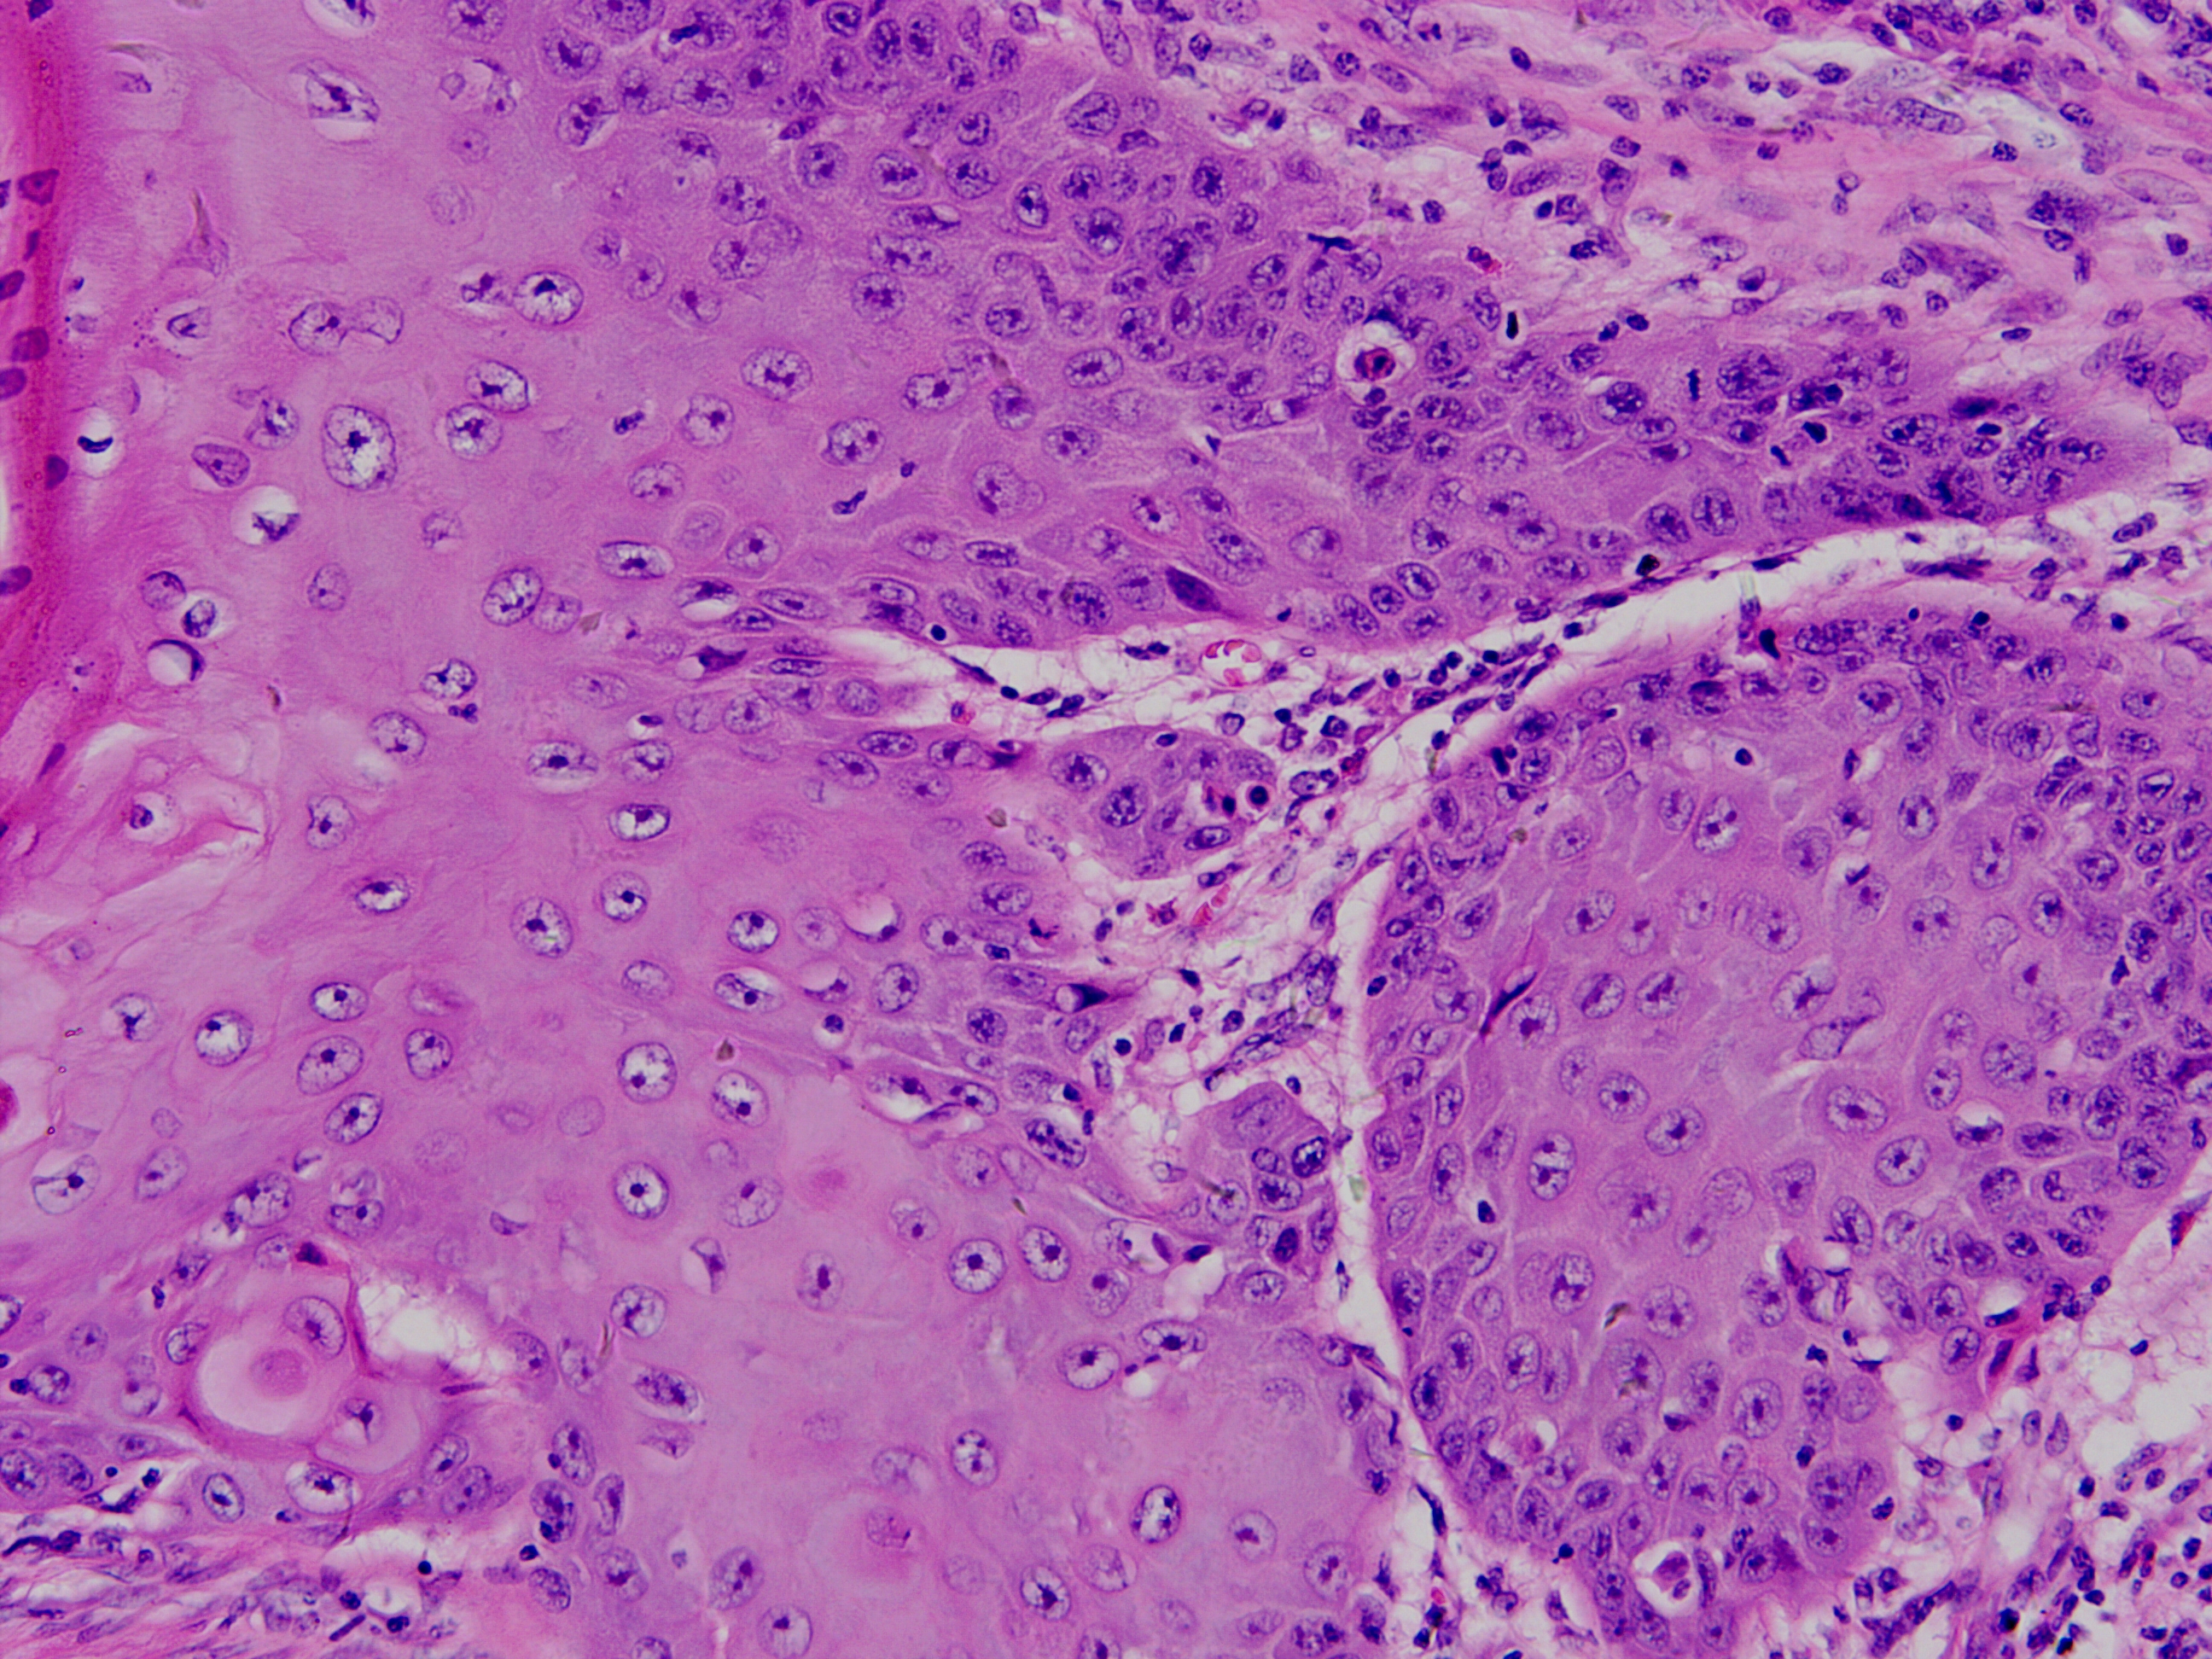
Figure 1. H&E, original magnification ×200.
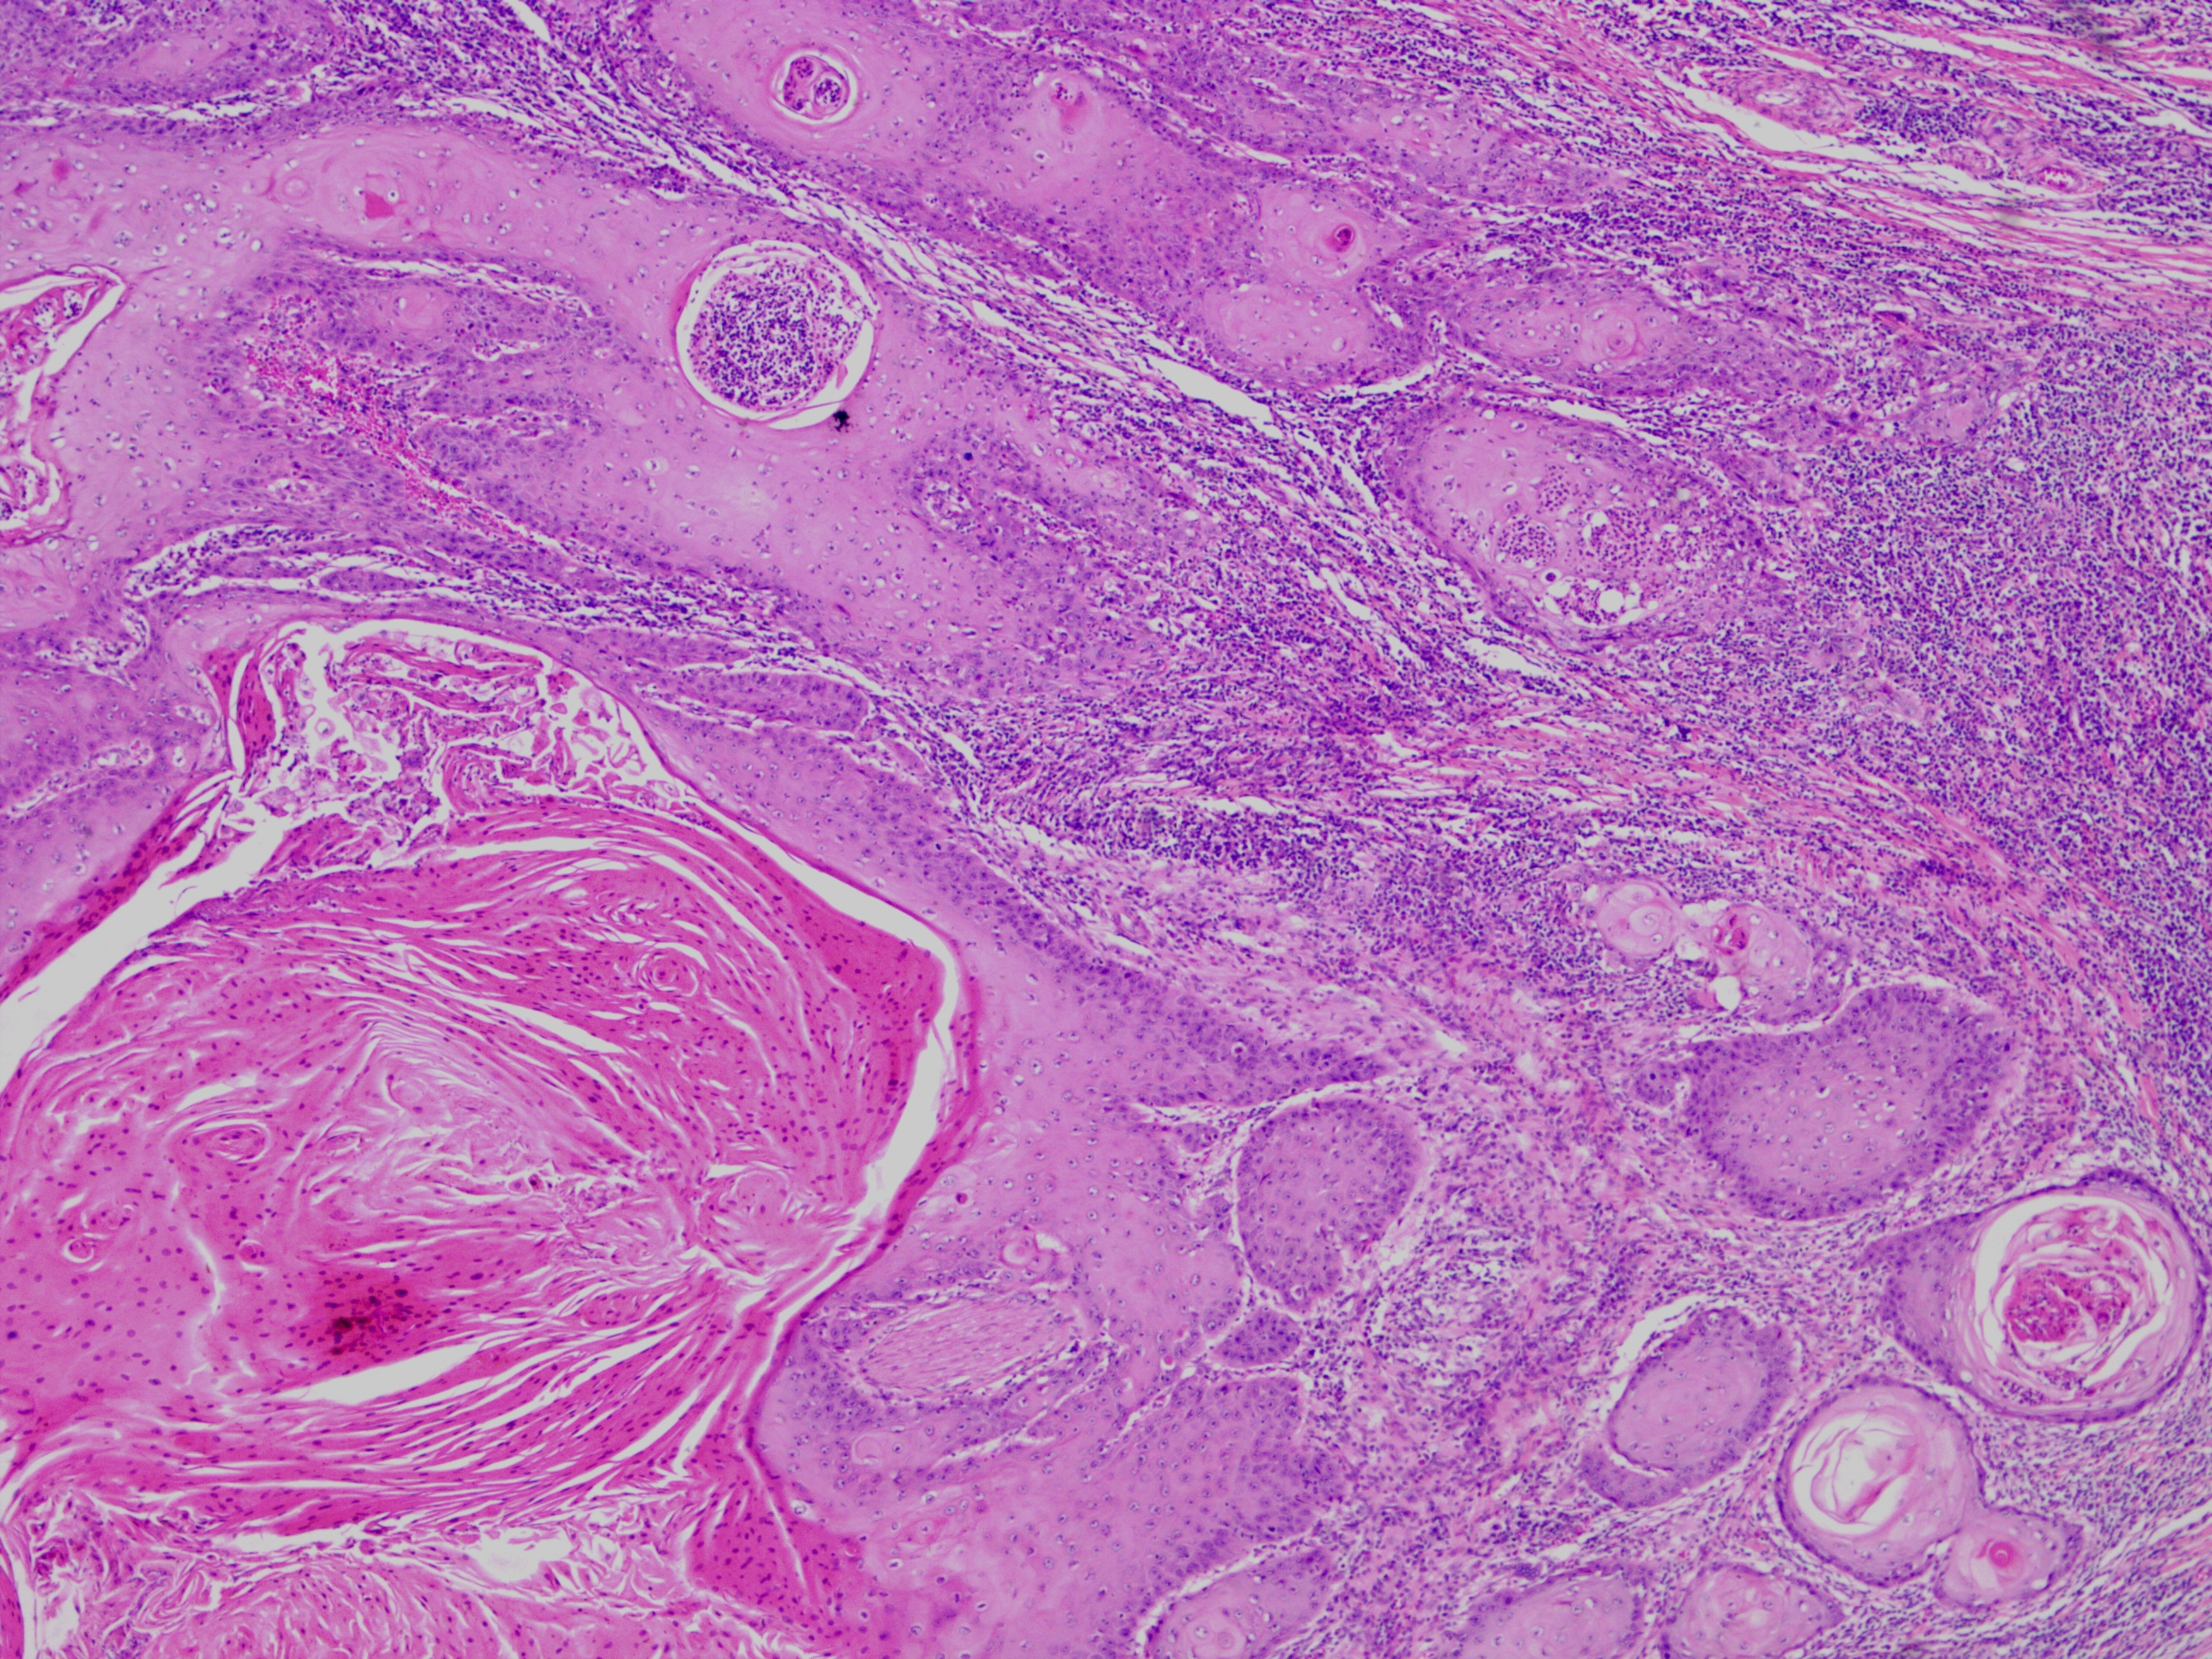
Figure 2. H&E, original magnification ×40.
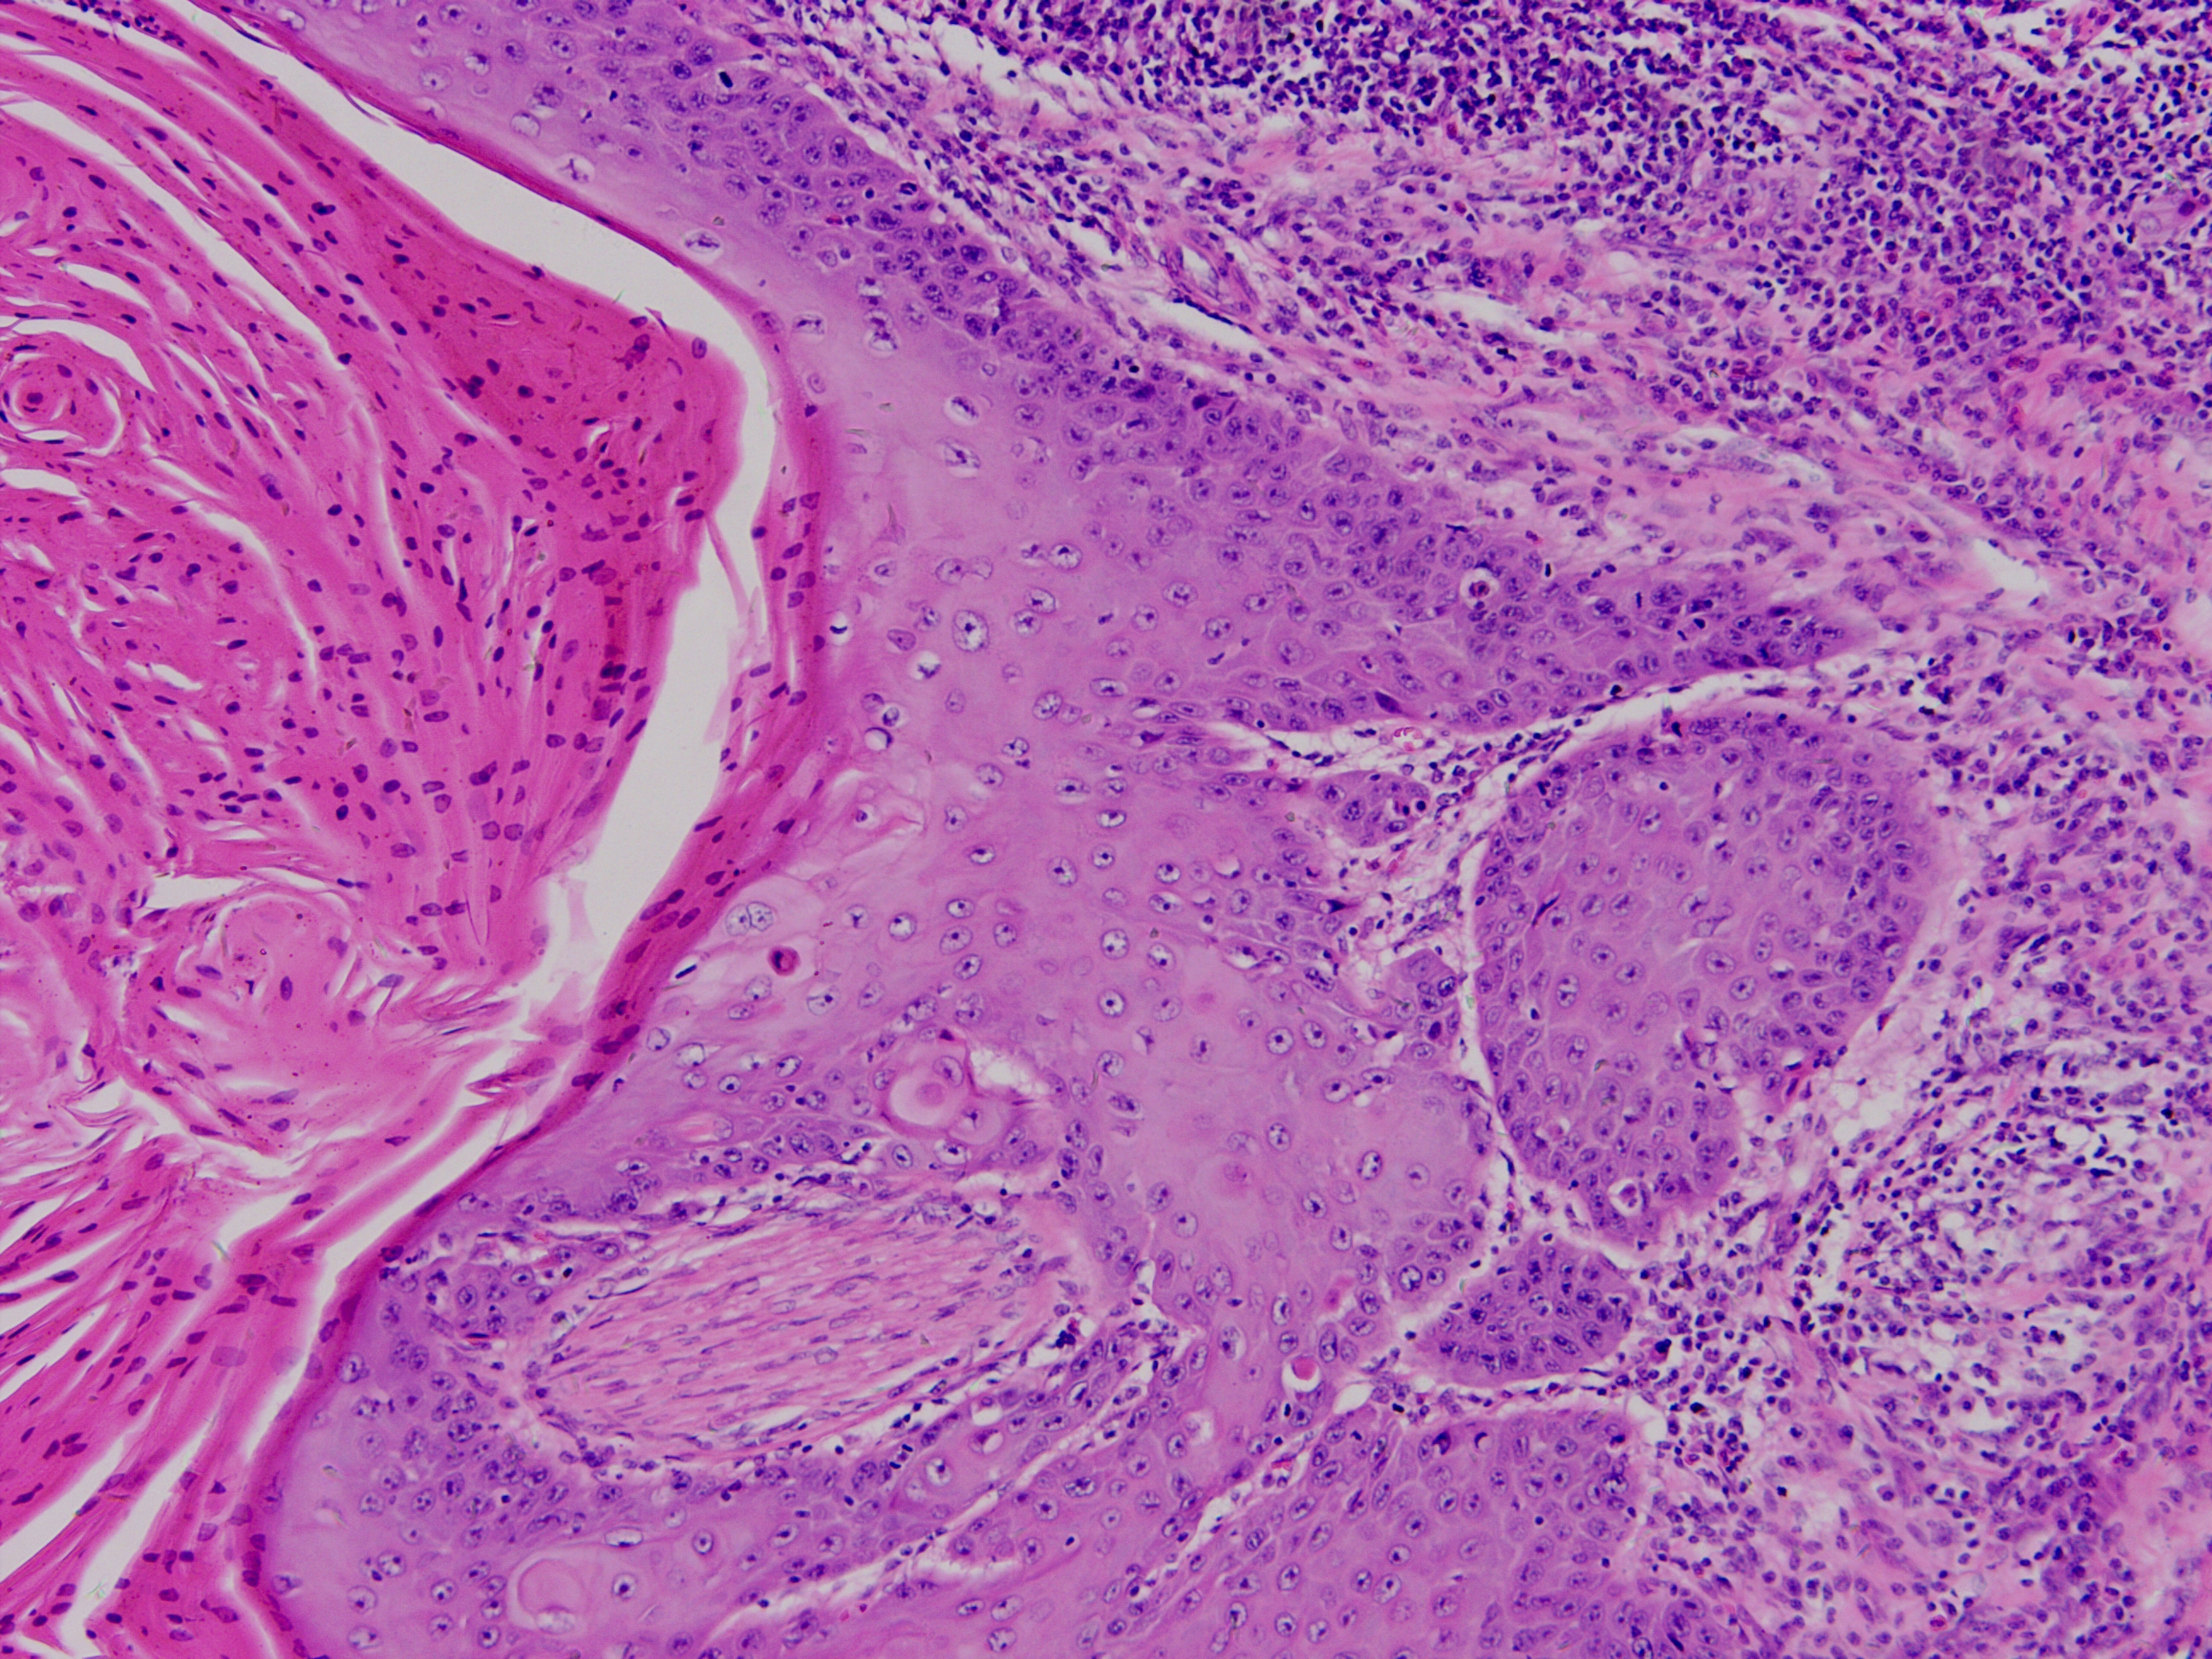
Figure 3. H&E, original magnification ×100.
Formalin-fixed, paraffin-embedded tissue from the buccal mucosa, stained with H&E; three microscope photos from the center of the lesion.
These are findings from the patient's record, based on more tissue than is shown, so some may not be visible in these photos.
The tumor was diagnosed as squamous cell carcinoma (SCC), well differentiated. No evidence of perineural invasion, vascular invasion or regional lymph node metastasis is recorded. The resection margin was negative.